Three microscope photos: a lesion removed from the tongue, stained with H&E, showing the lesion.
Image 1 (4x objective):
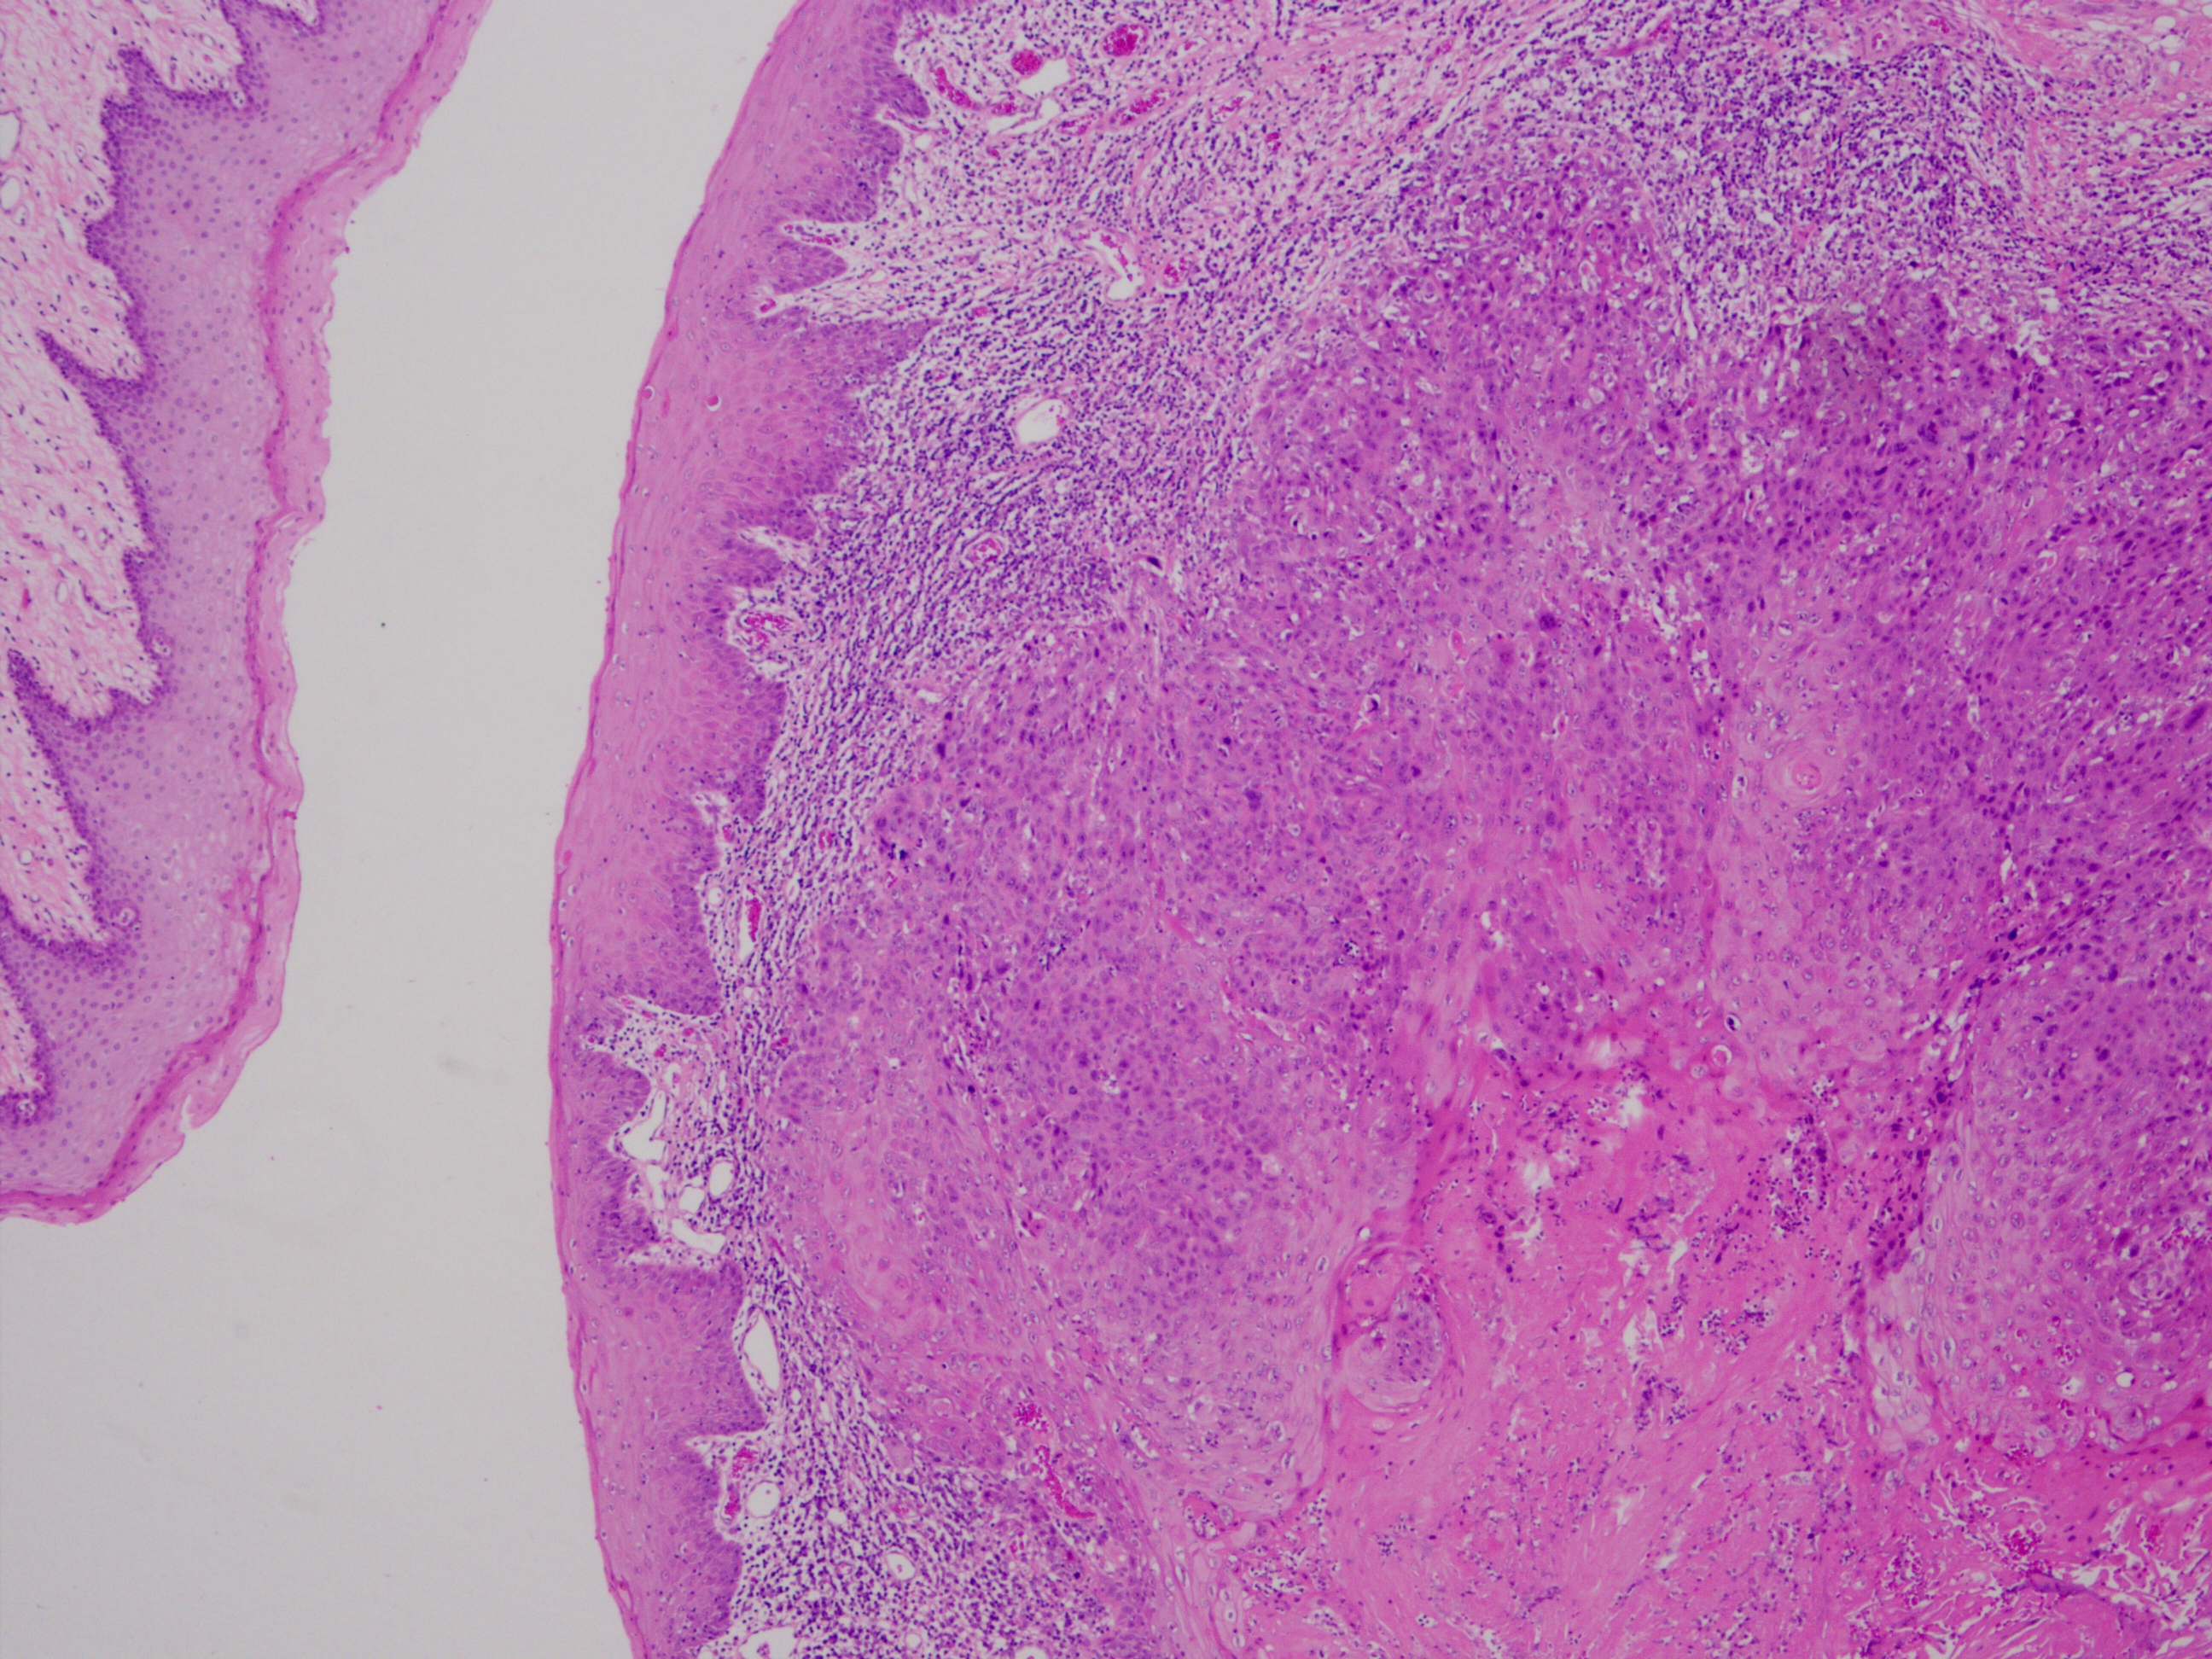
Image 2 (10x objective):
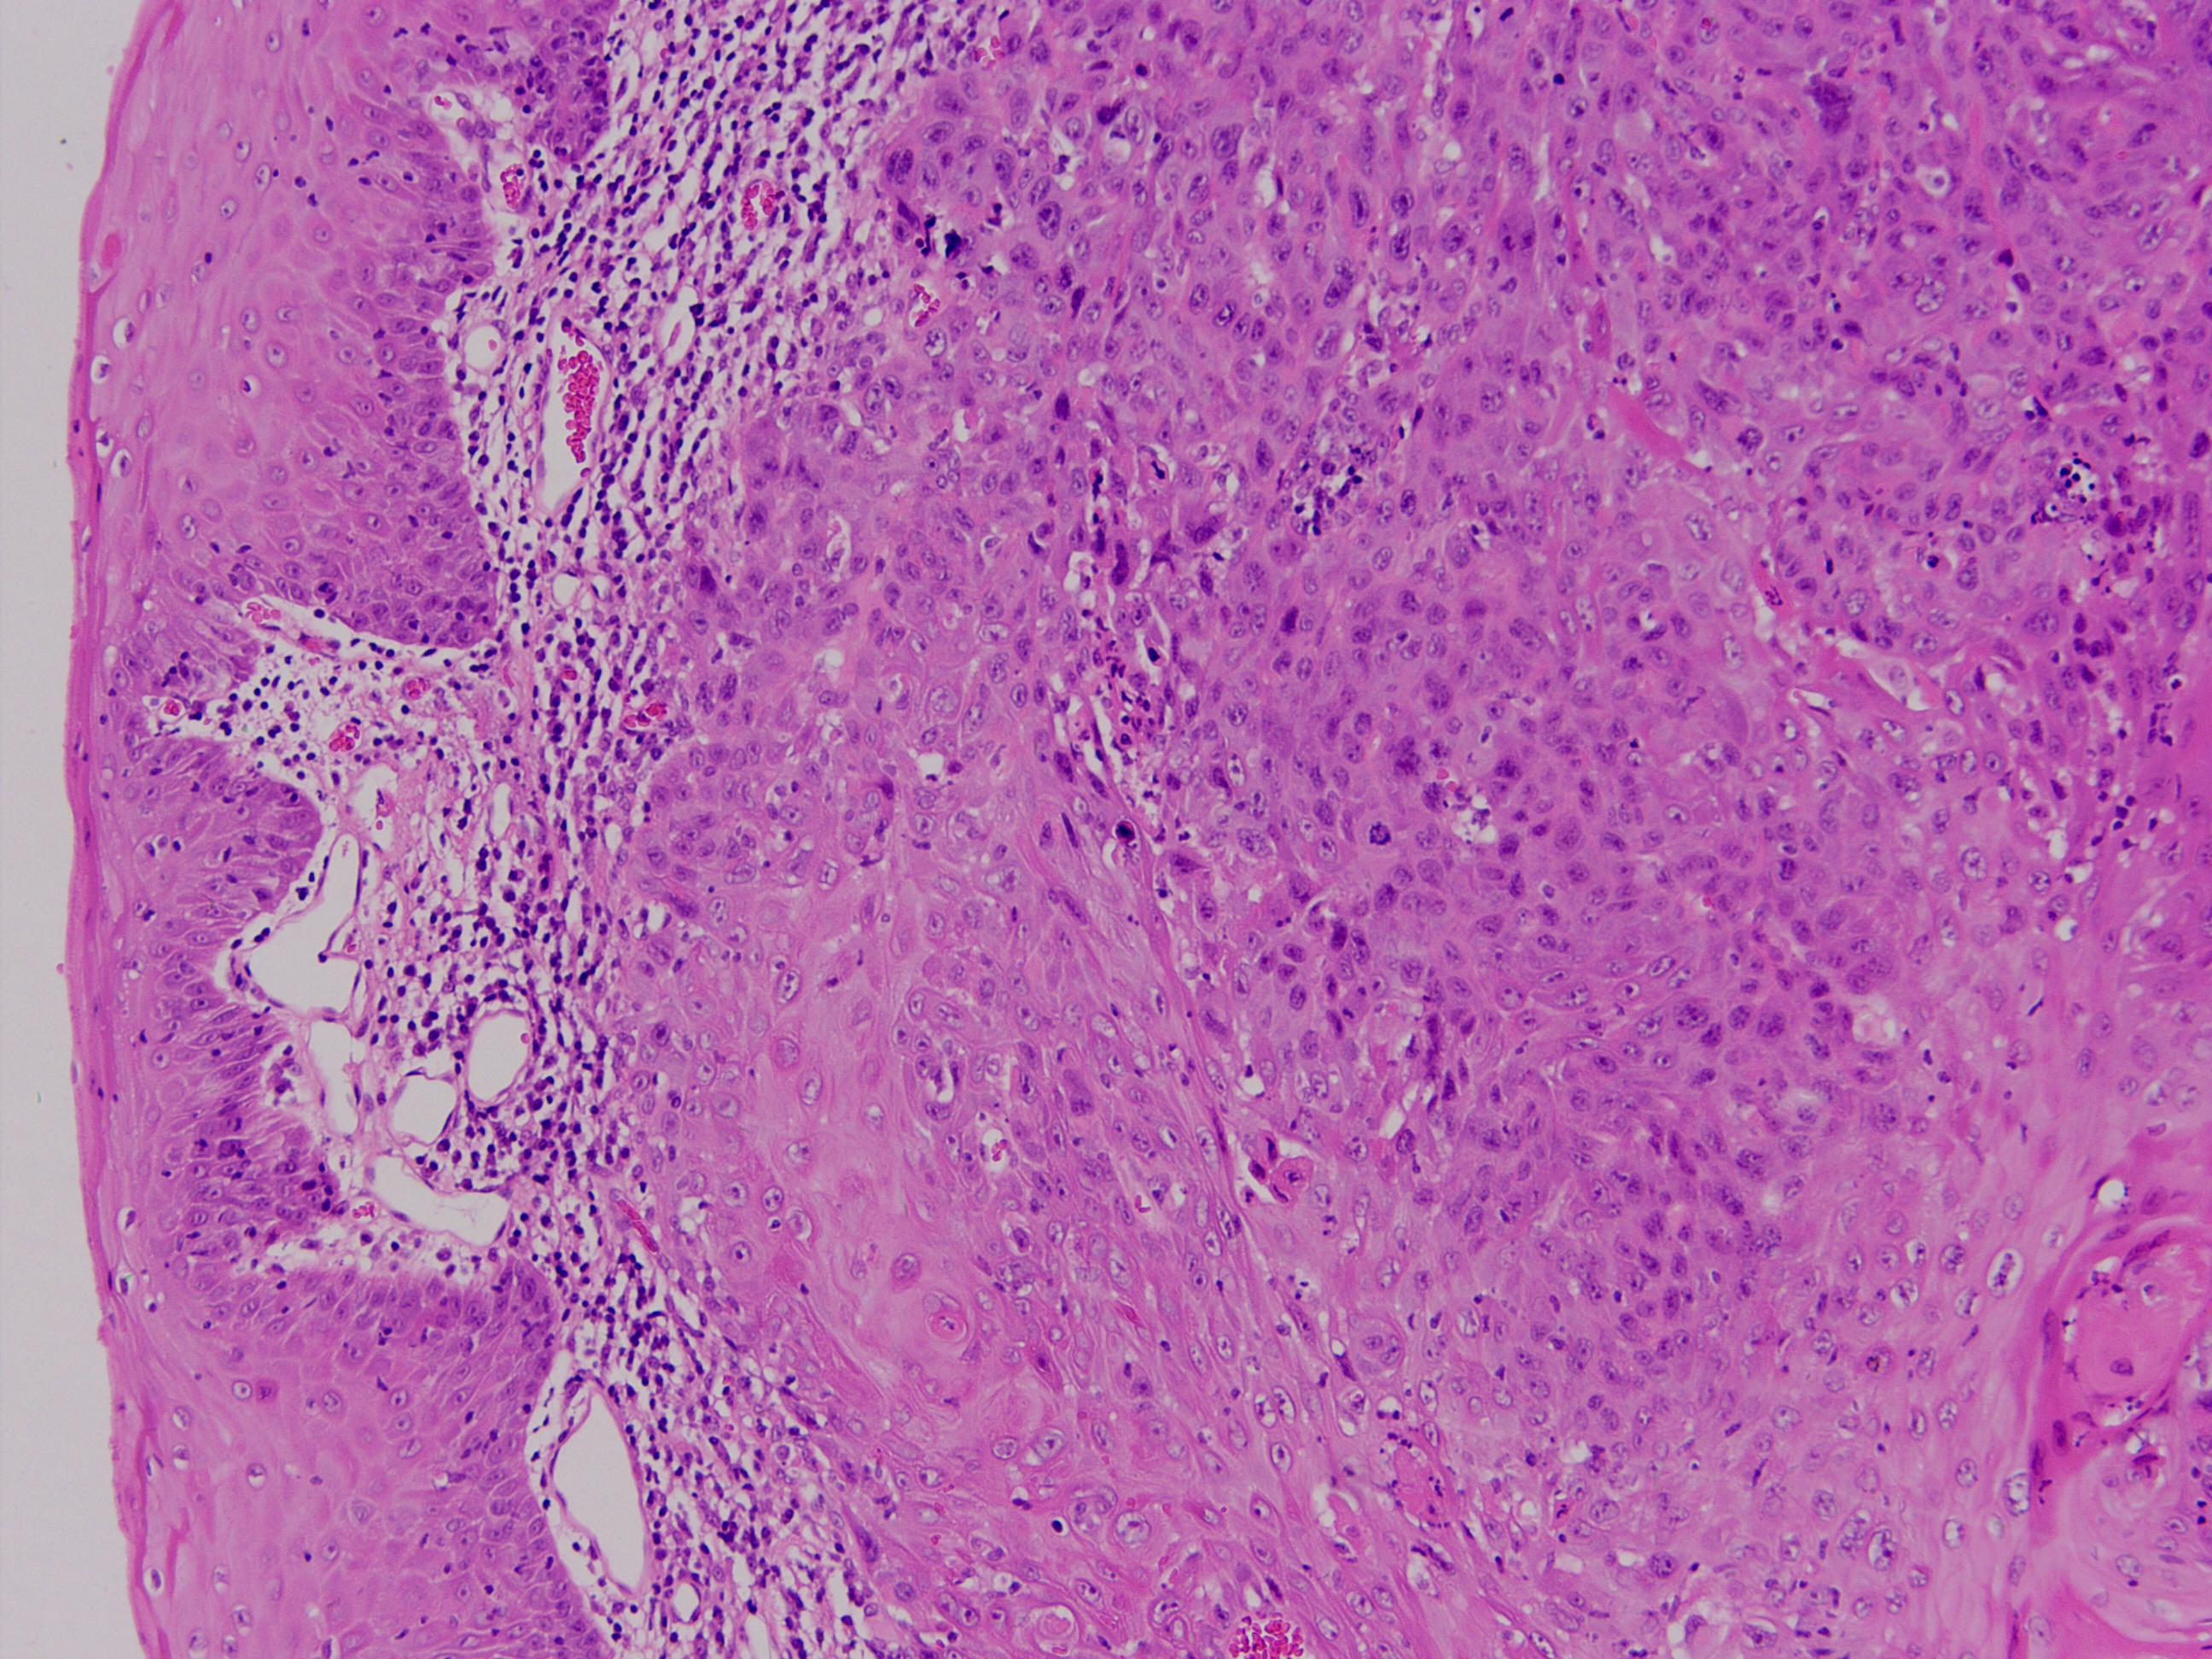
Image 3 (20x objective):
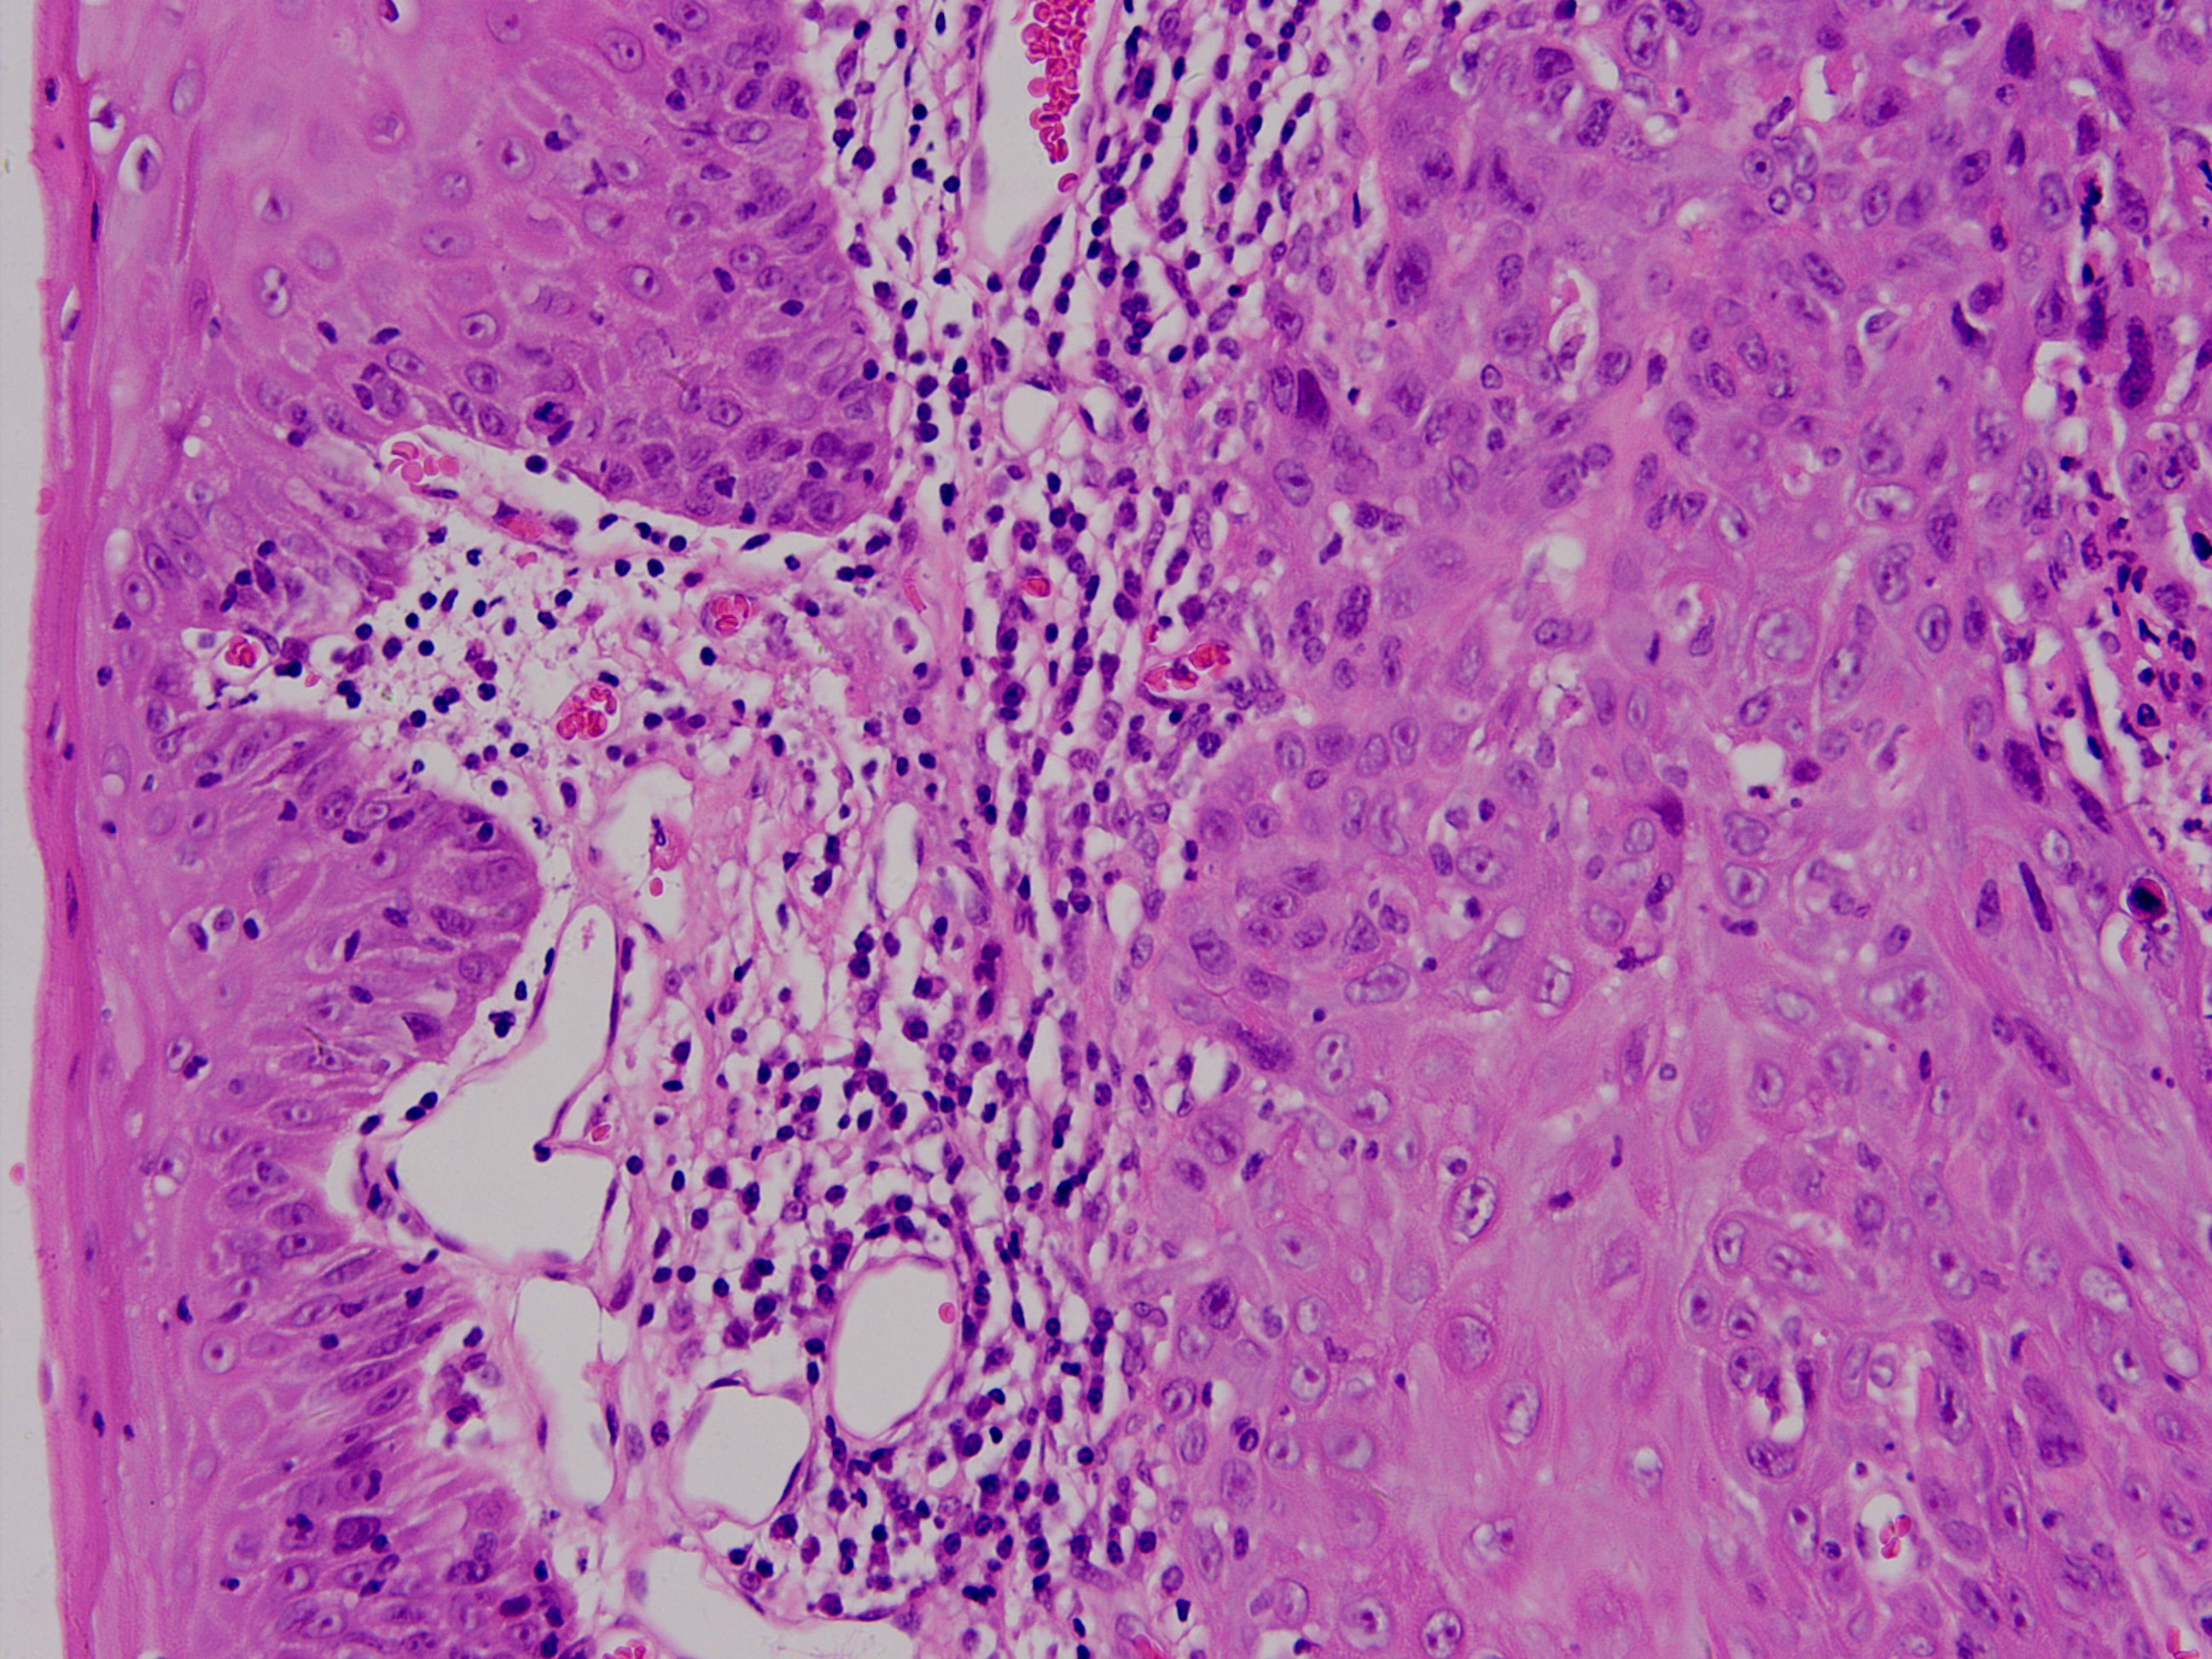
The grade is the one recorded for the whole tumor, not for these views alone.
{
  "diagnosis": "squamous cell carcinoma",
  "differentiation": "moderately differentiated"
}